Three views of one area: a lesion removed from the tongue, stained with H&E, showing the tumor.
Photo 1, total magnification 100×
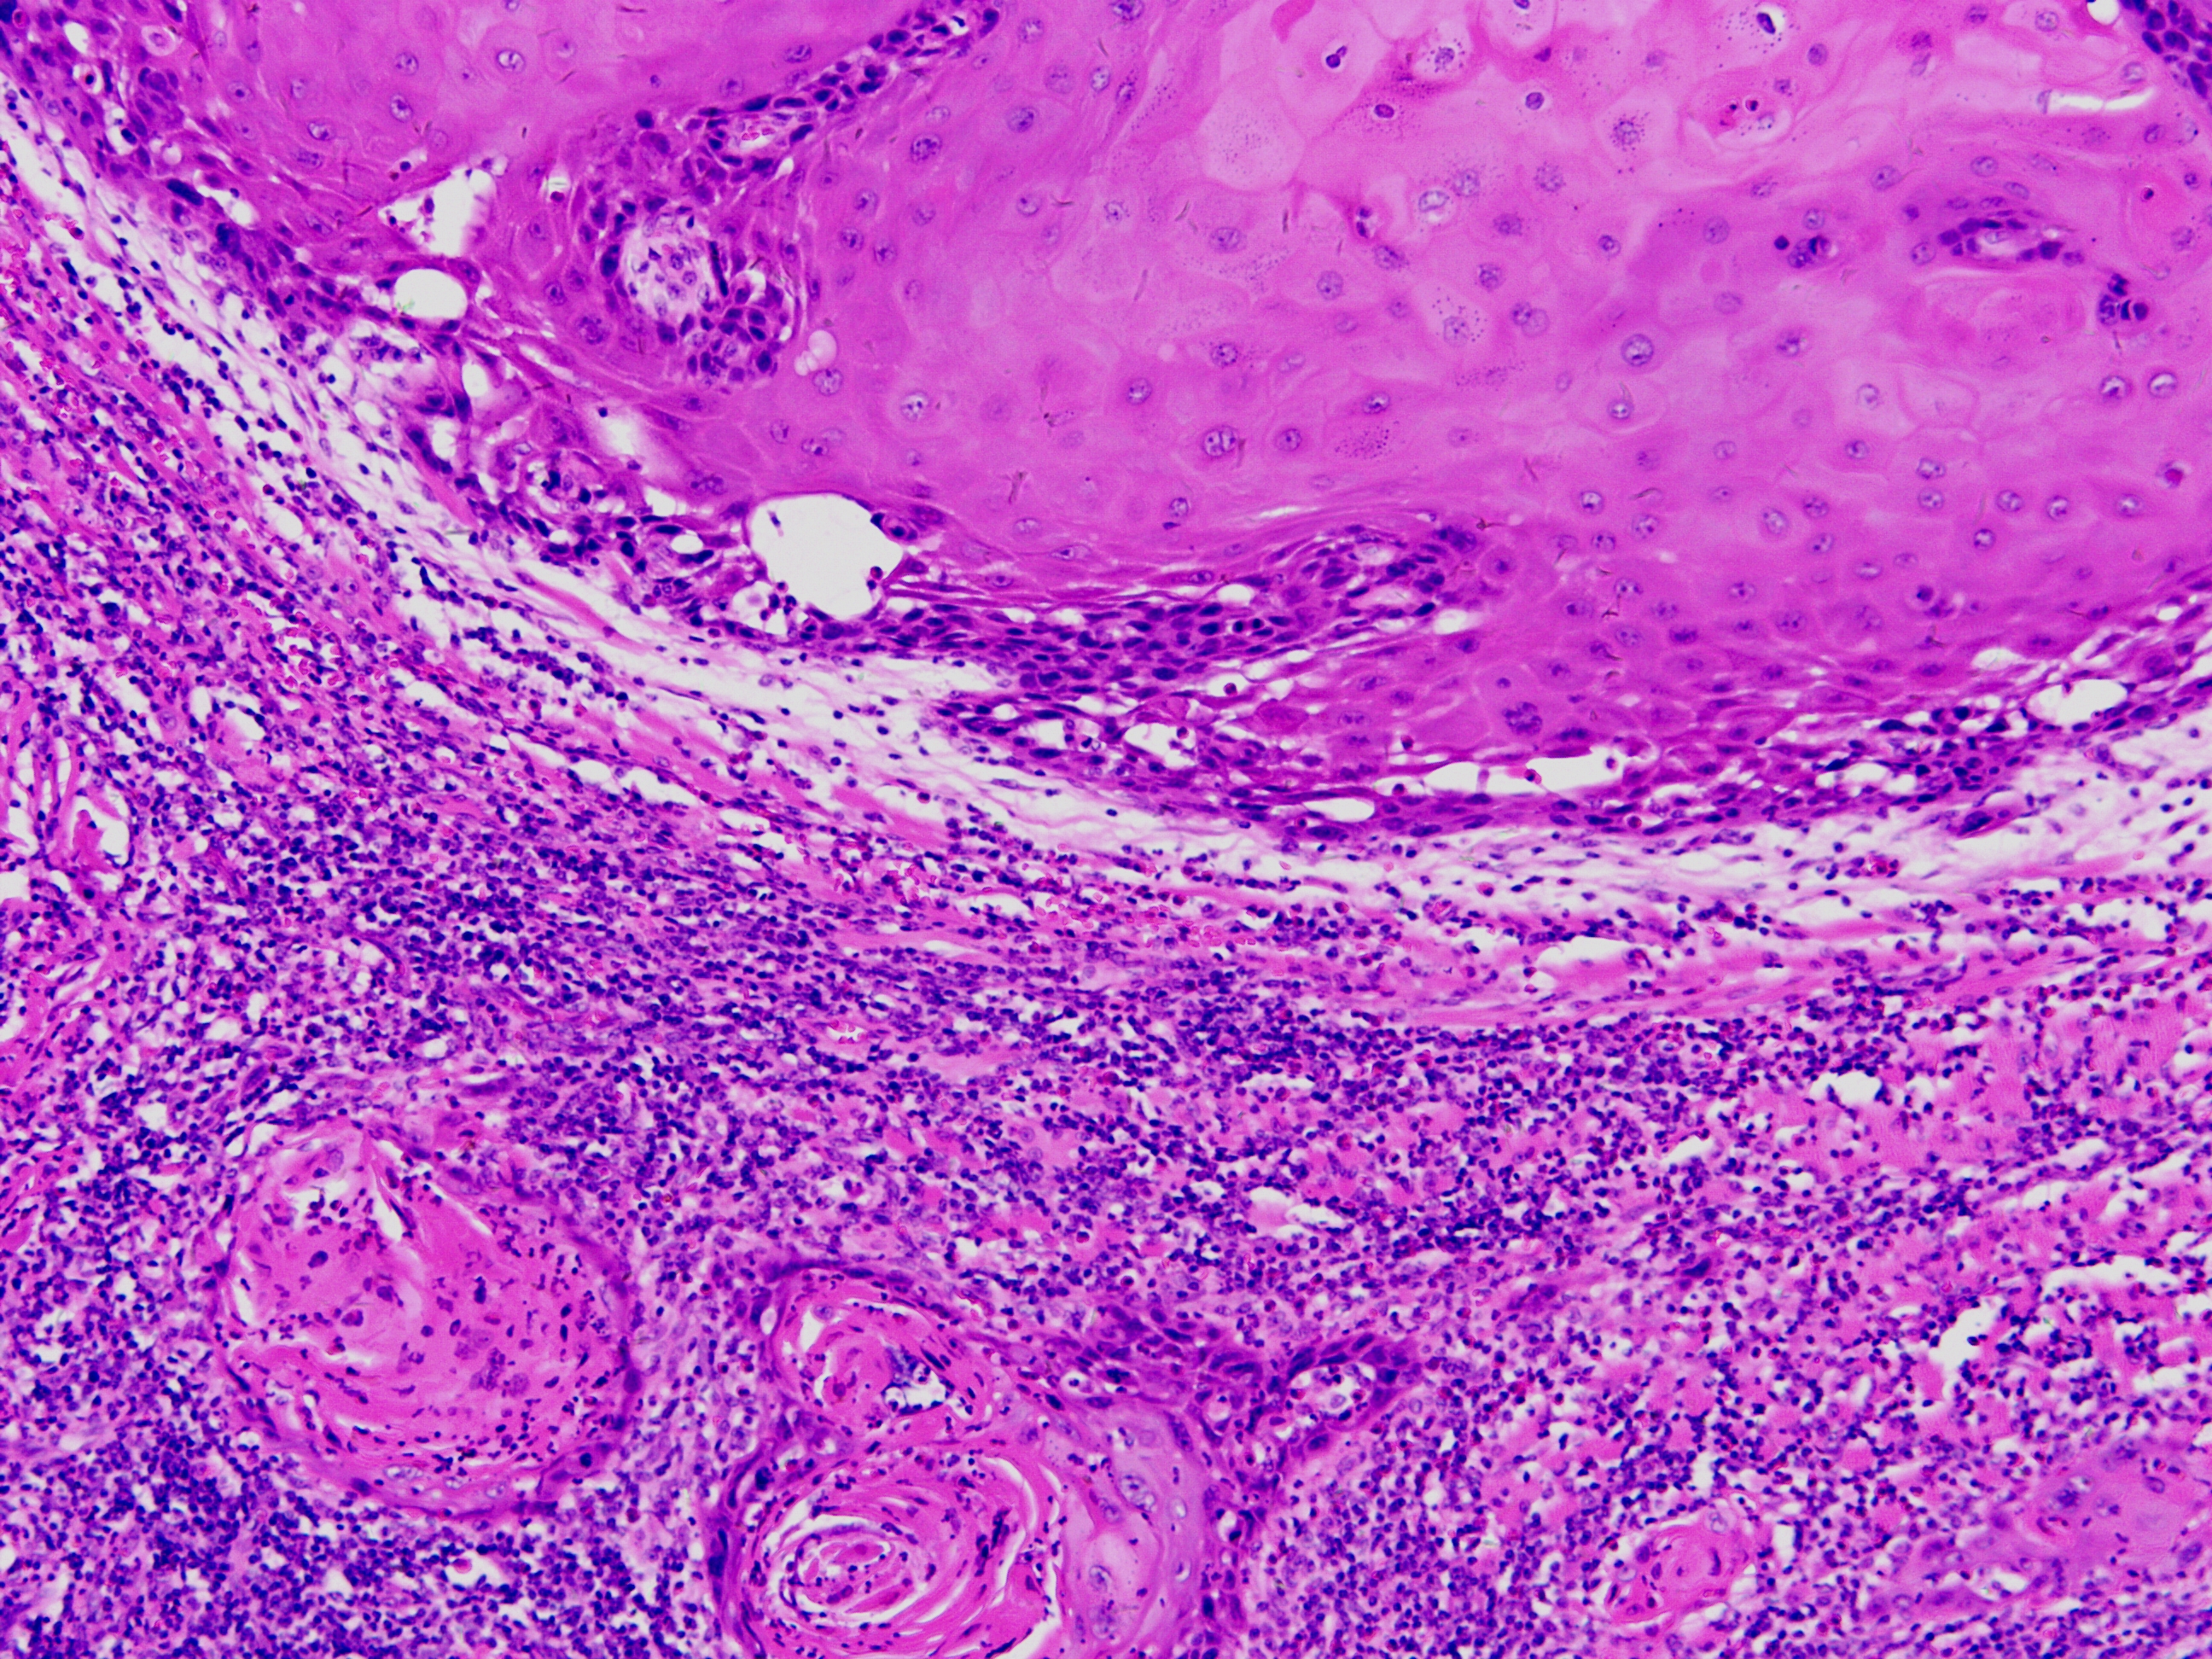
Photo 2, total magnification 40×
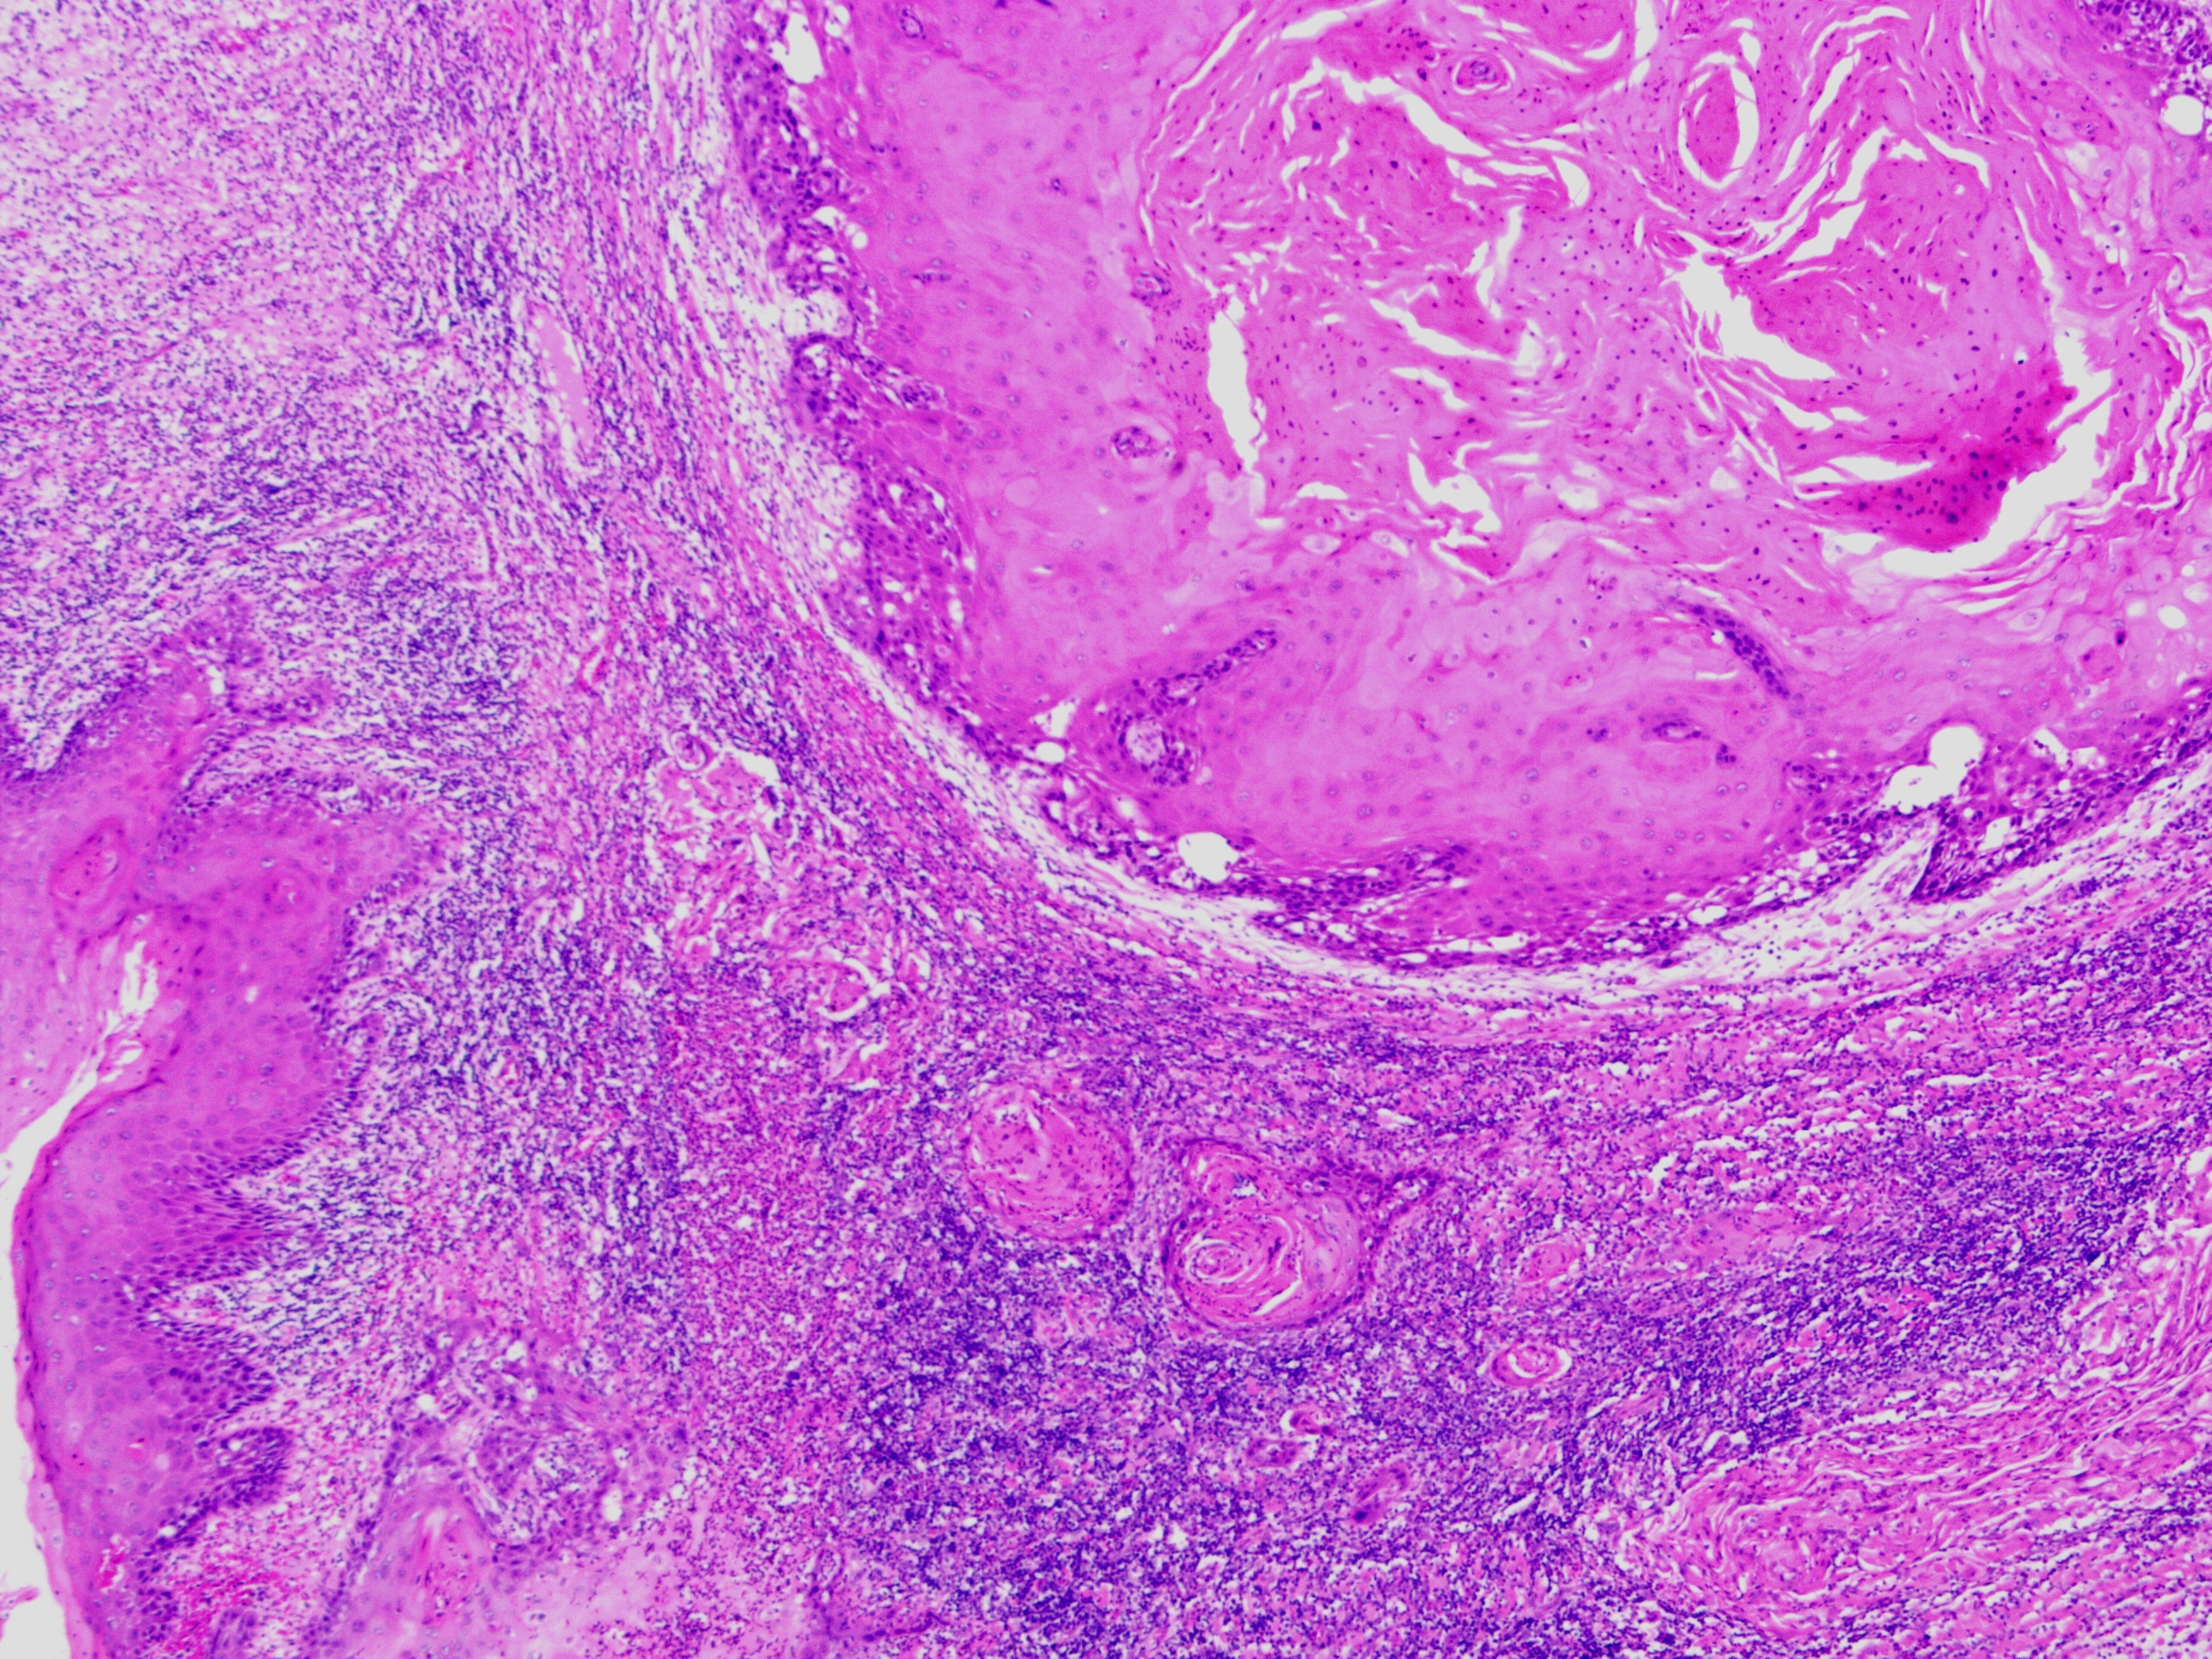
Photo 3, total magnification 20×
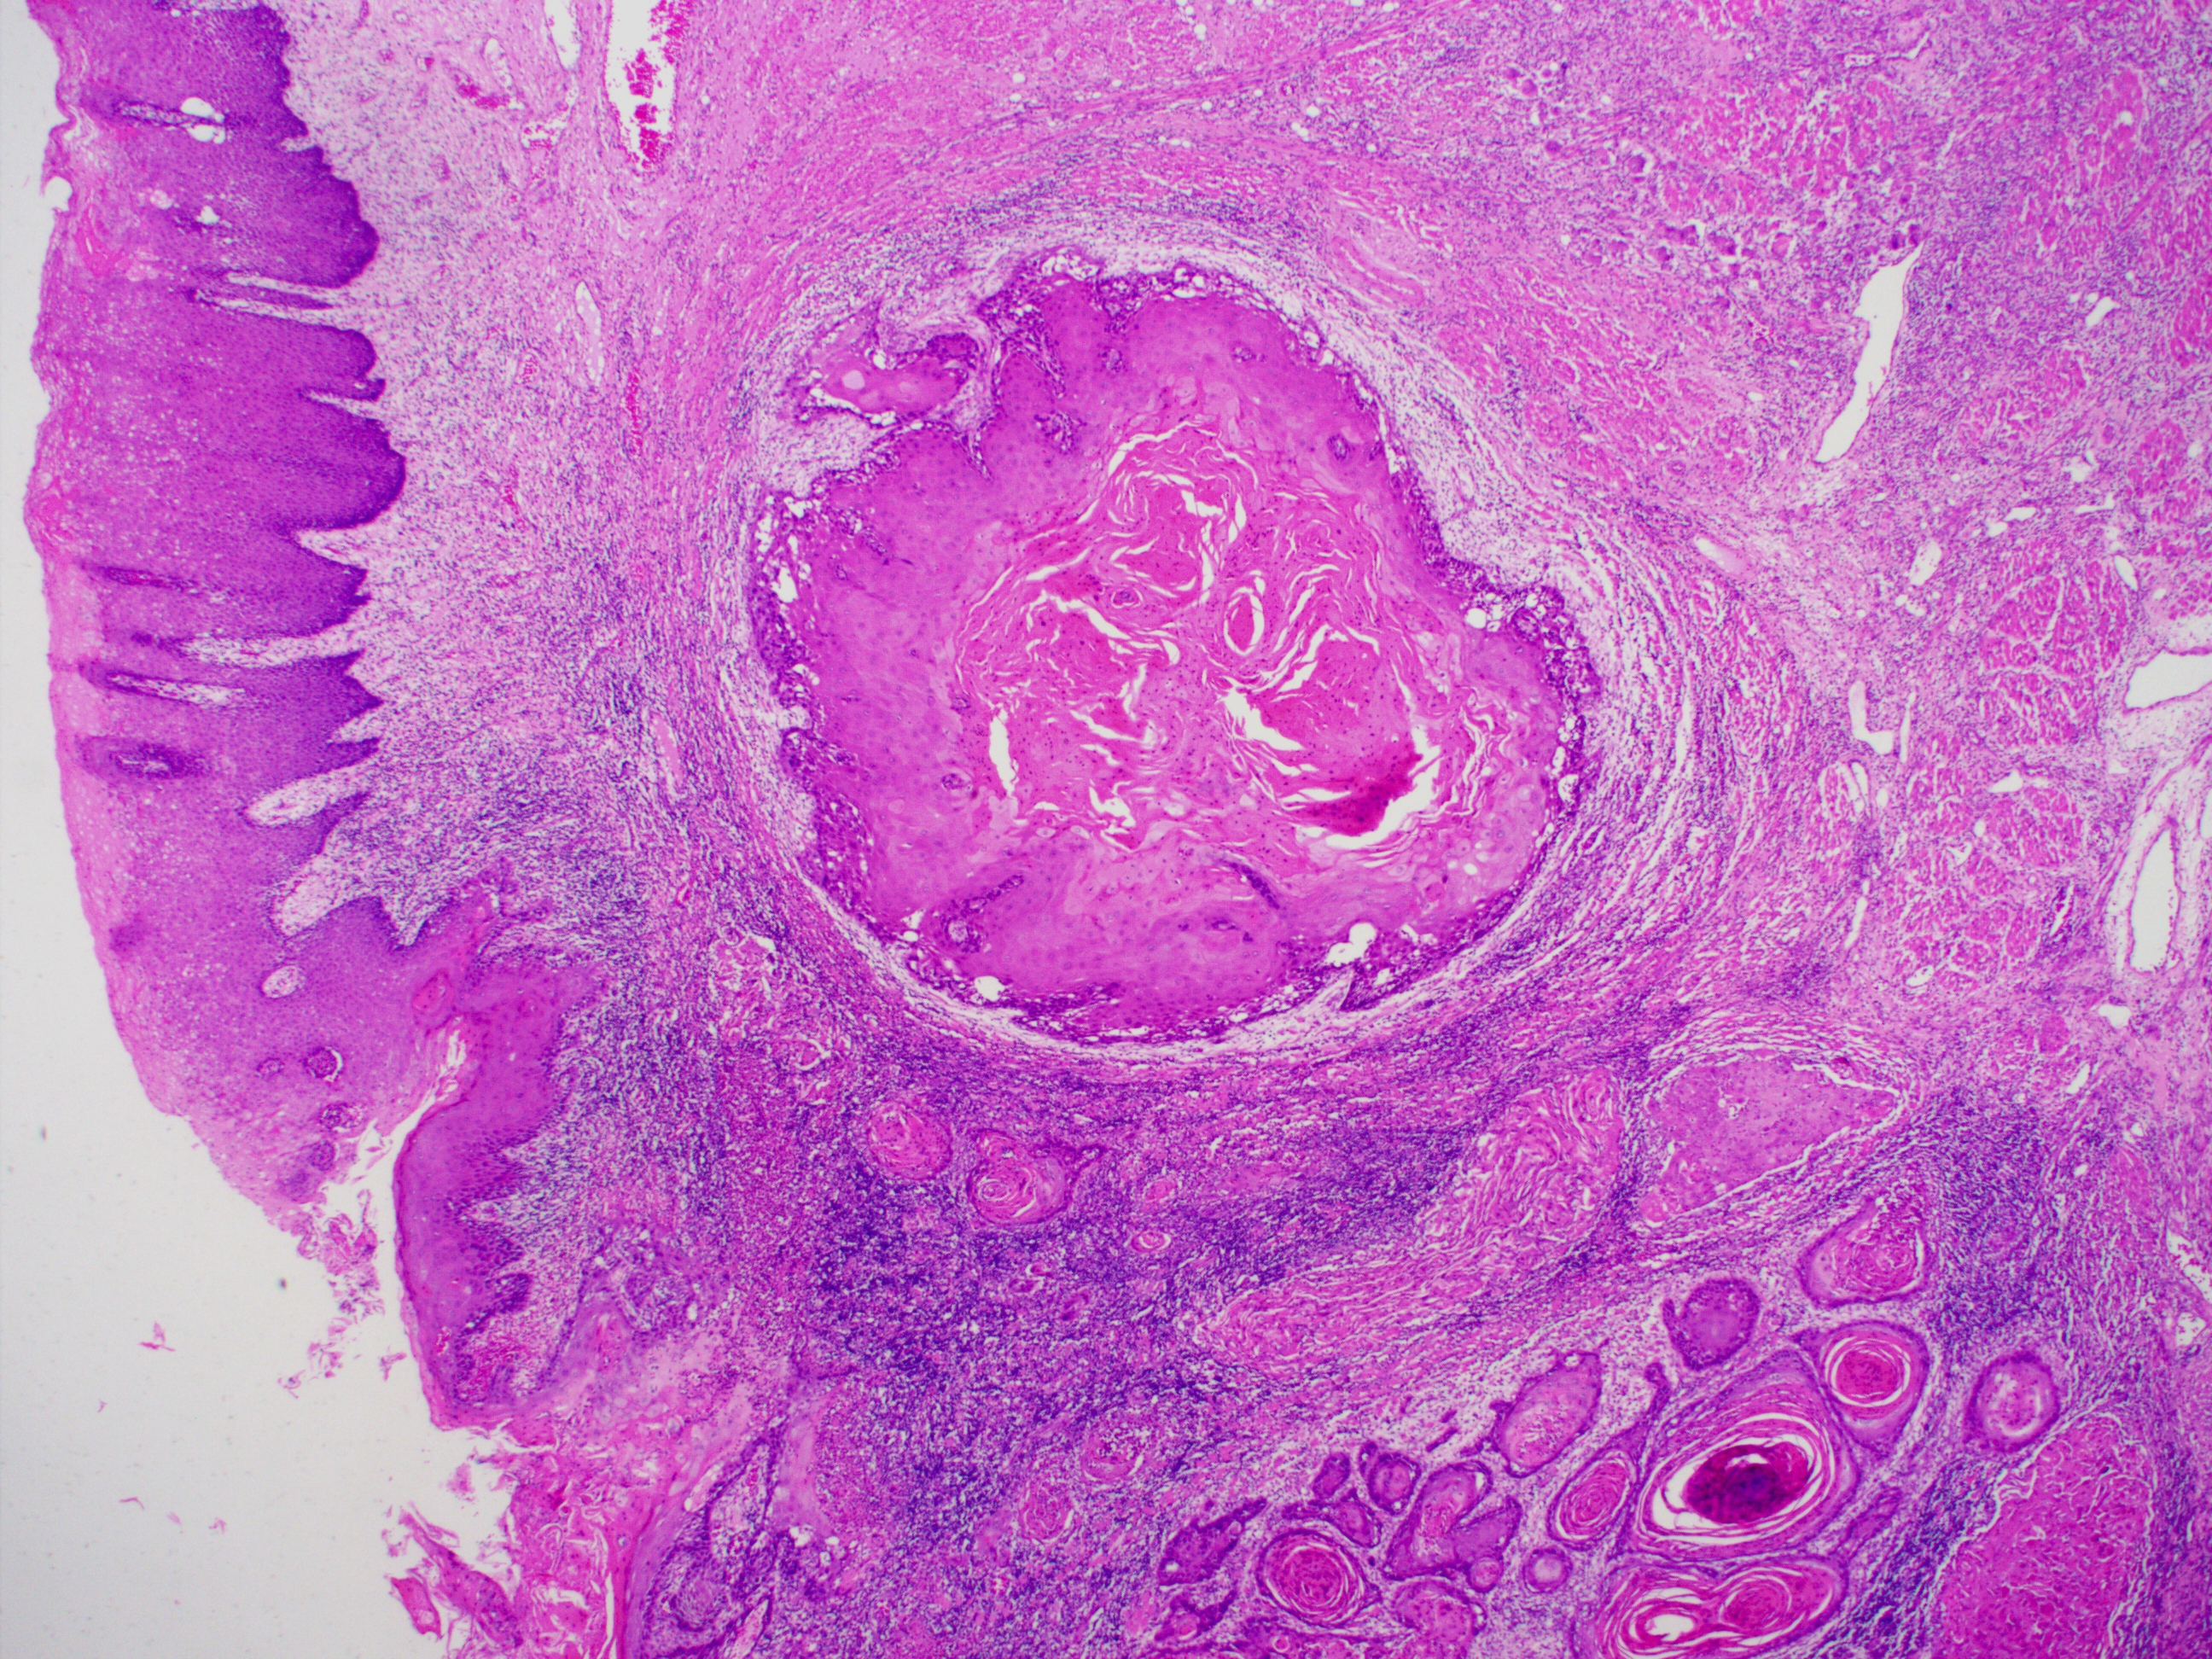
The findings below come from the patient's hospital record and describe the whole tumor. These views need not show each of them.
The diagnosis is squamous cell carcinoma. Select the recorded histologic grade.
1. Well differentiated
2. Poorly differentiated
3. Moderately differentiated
Answer: 1. Well differentiated.
The record shows no perineural invasion, intravascular tumor emboli or regional lymph node metastasis. The record gives the surgical margin as clear of tumor.